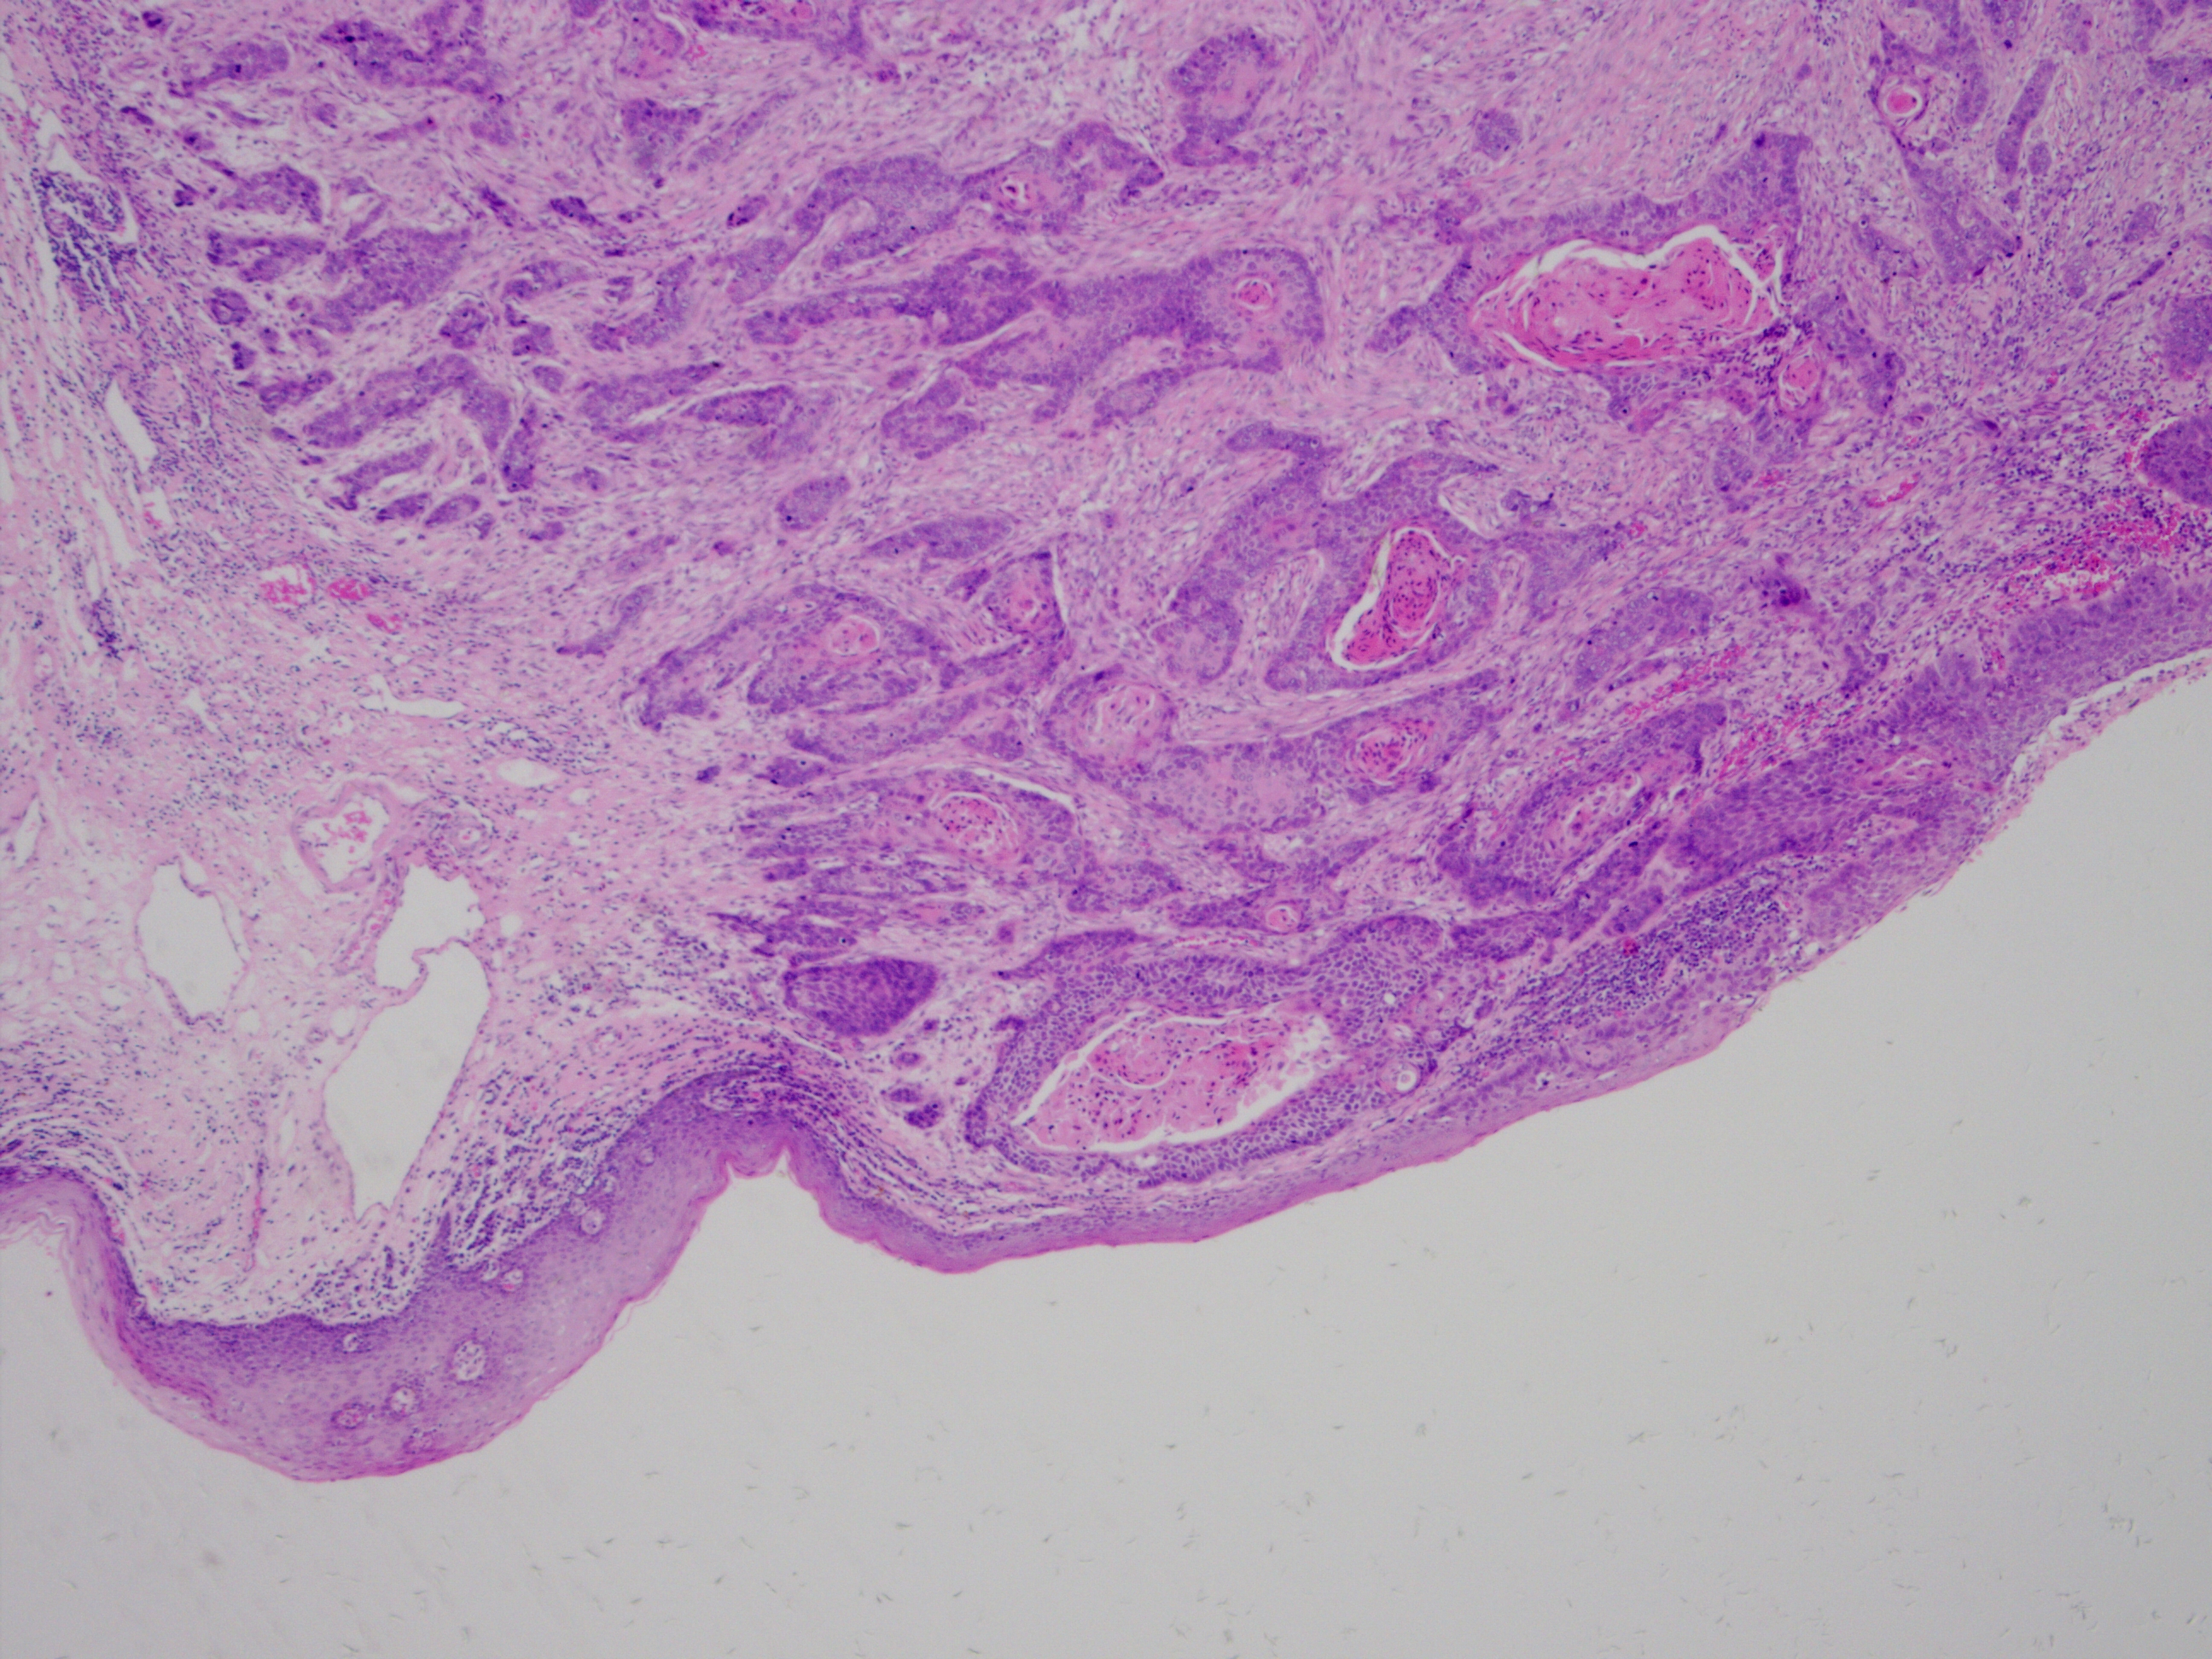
Figure 1. H&E, original magnification ×40.
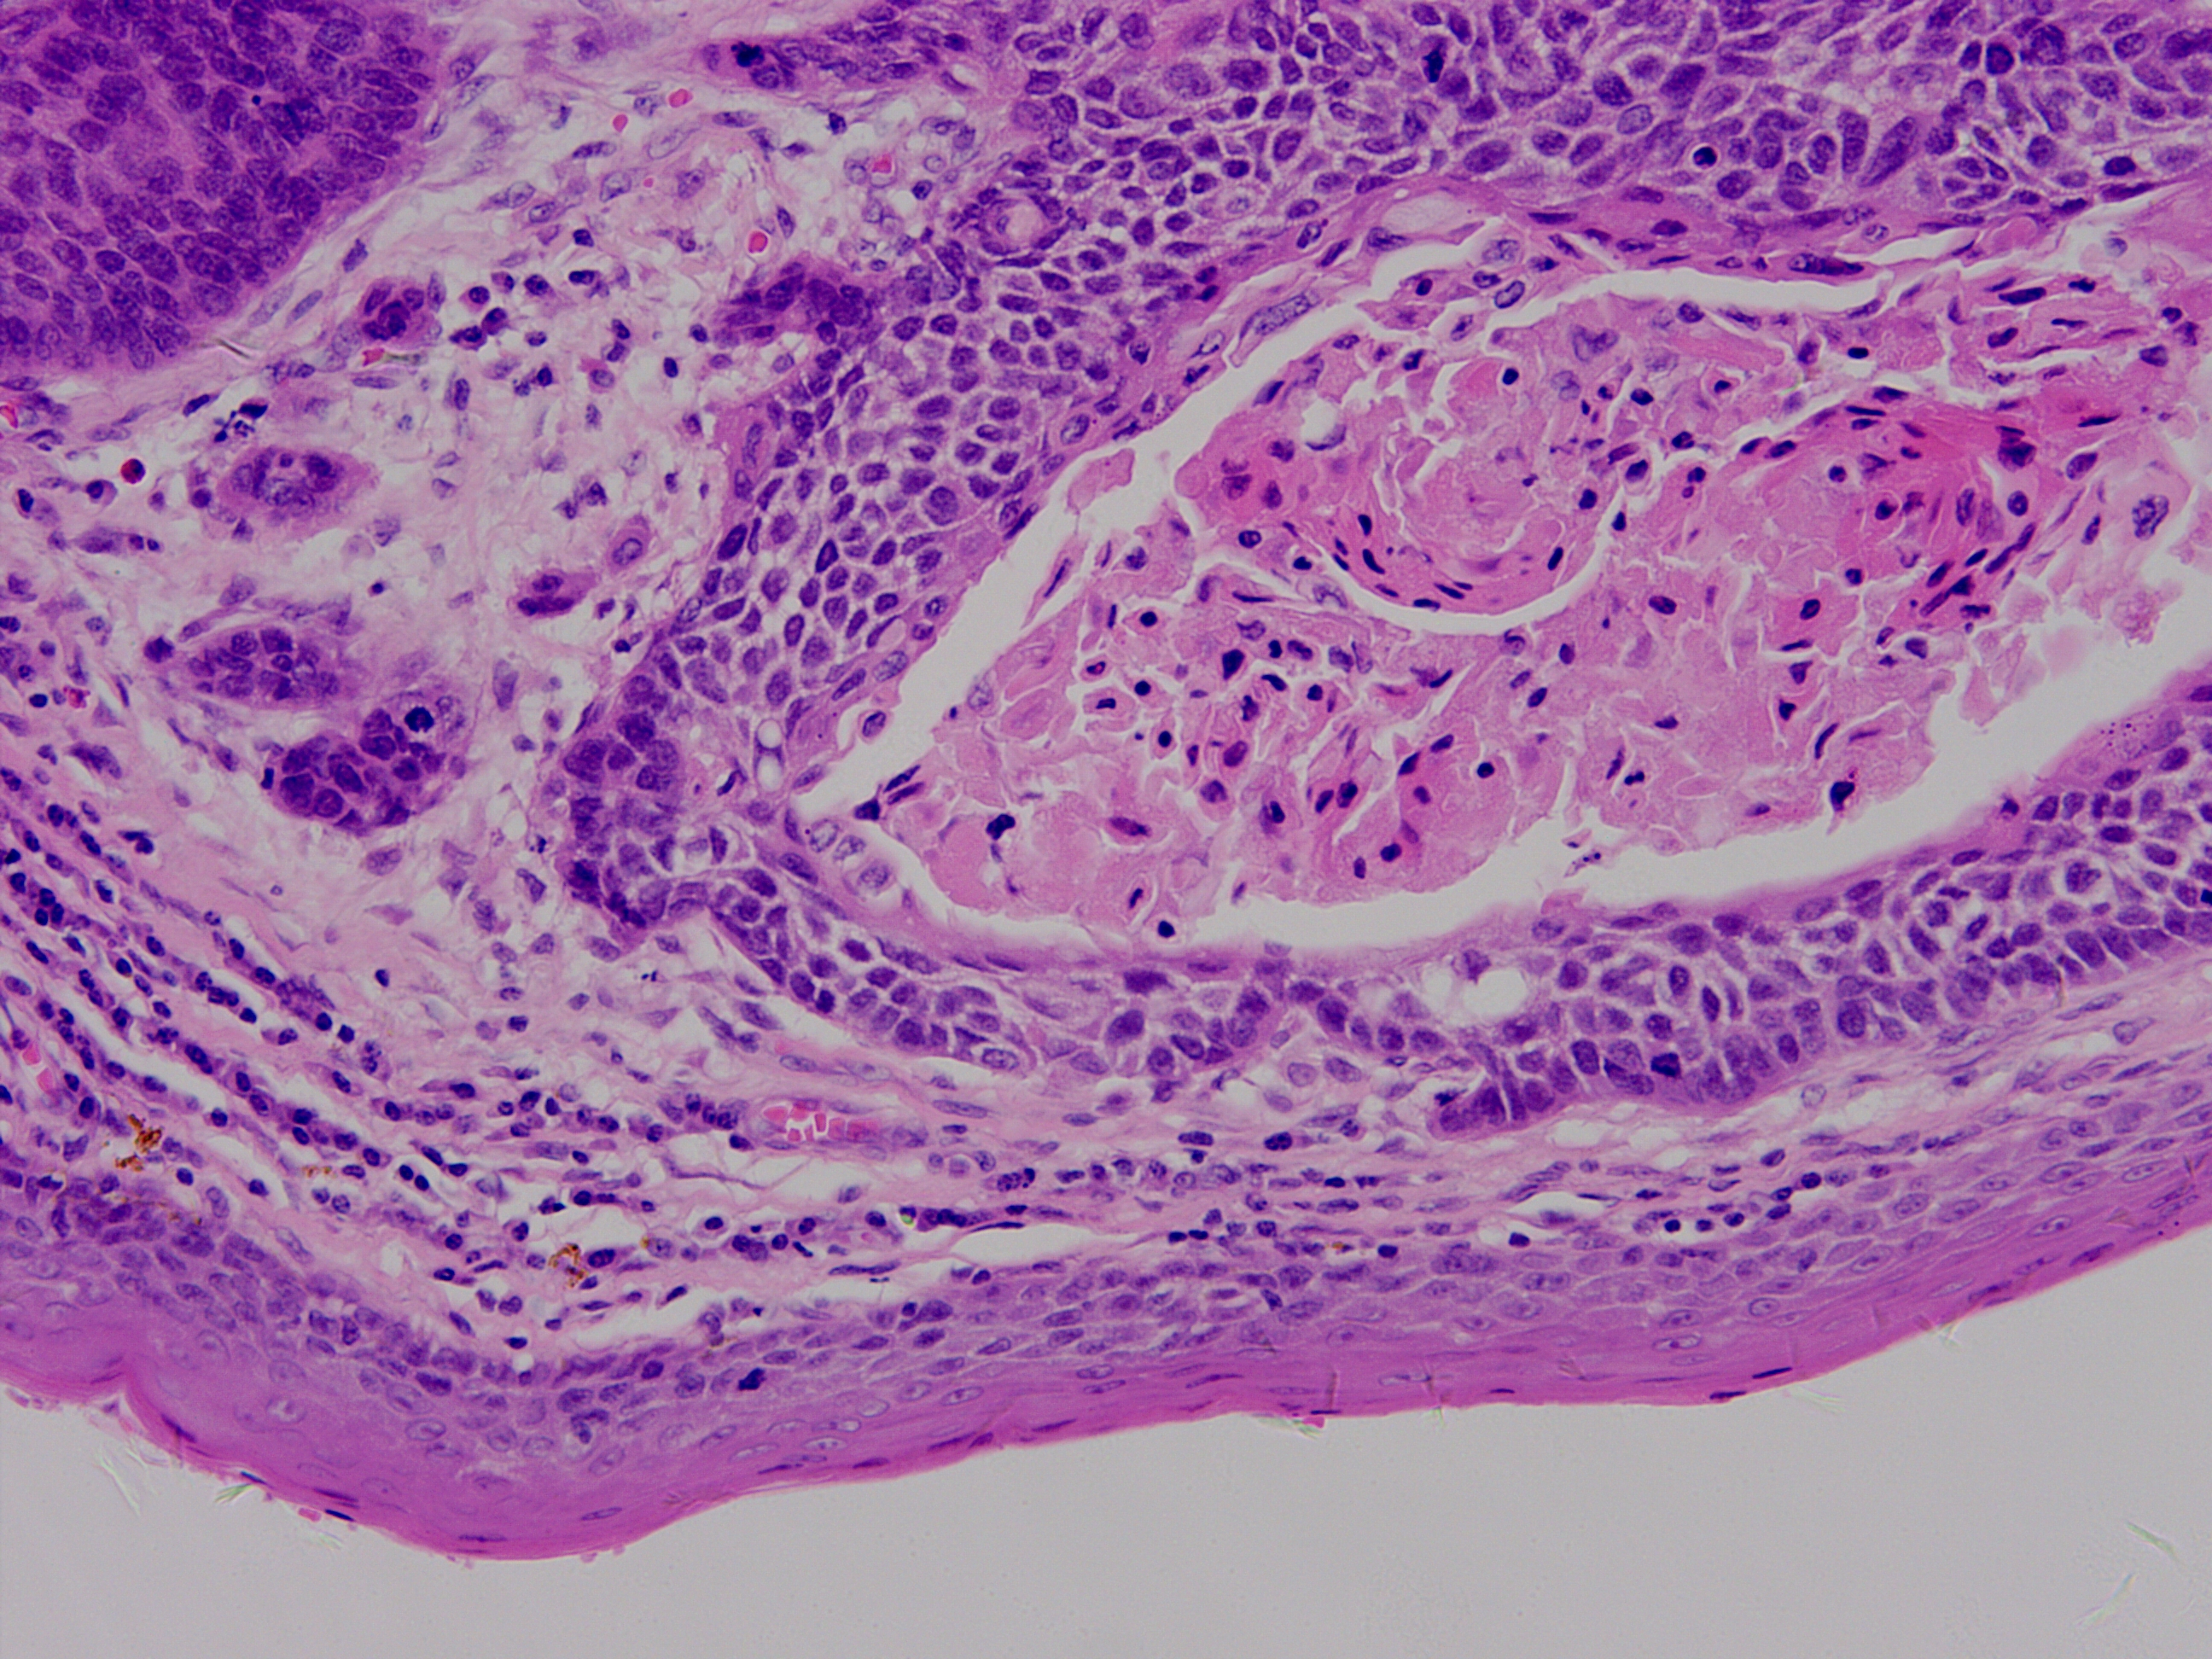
Figure 2. H&E, original magnification ×200.
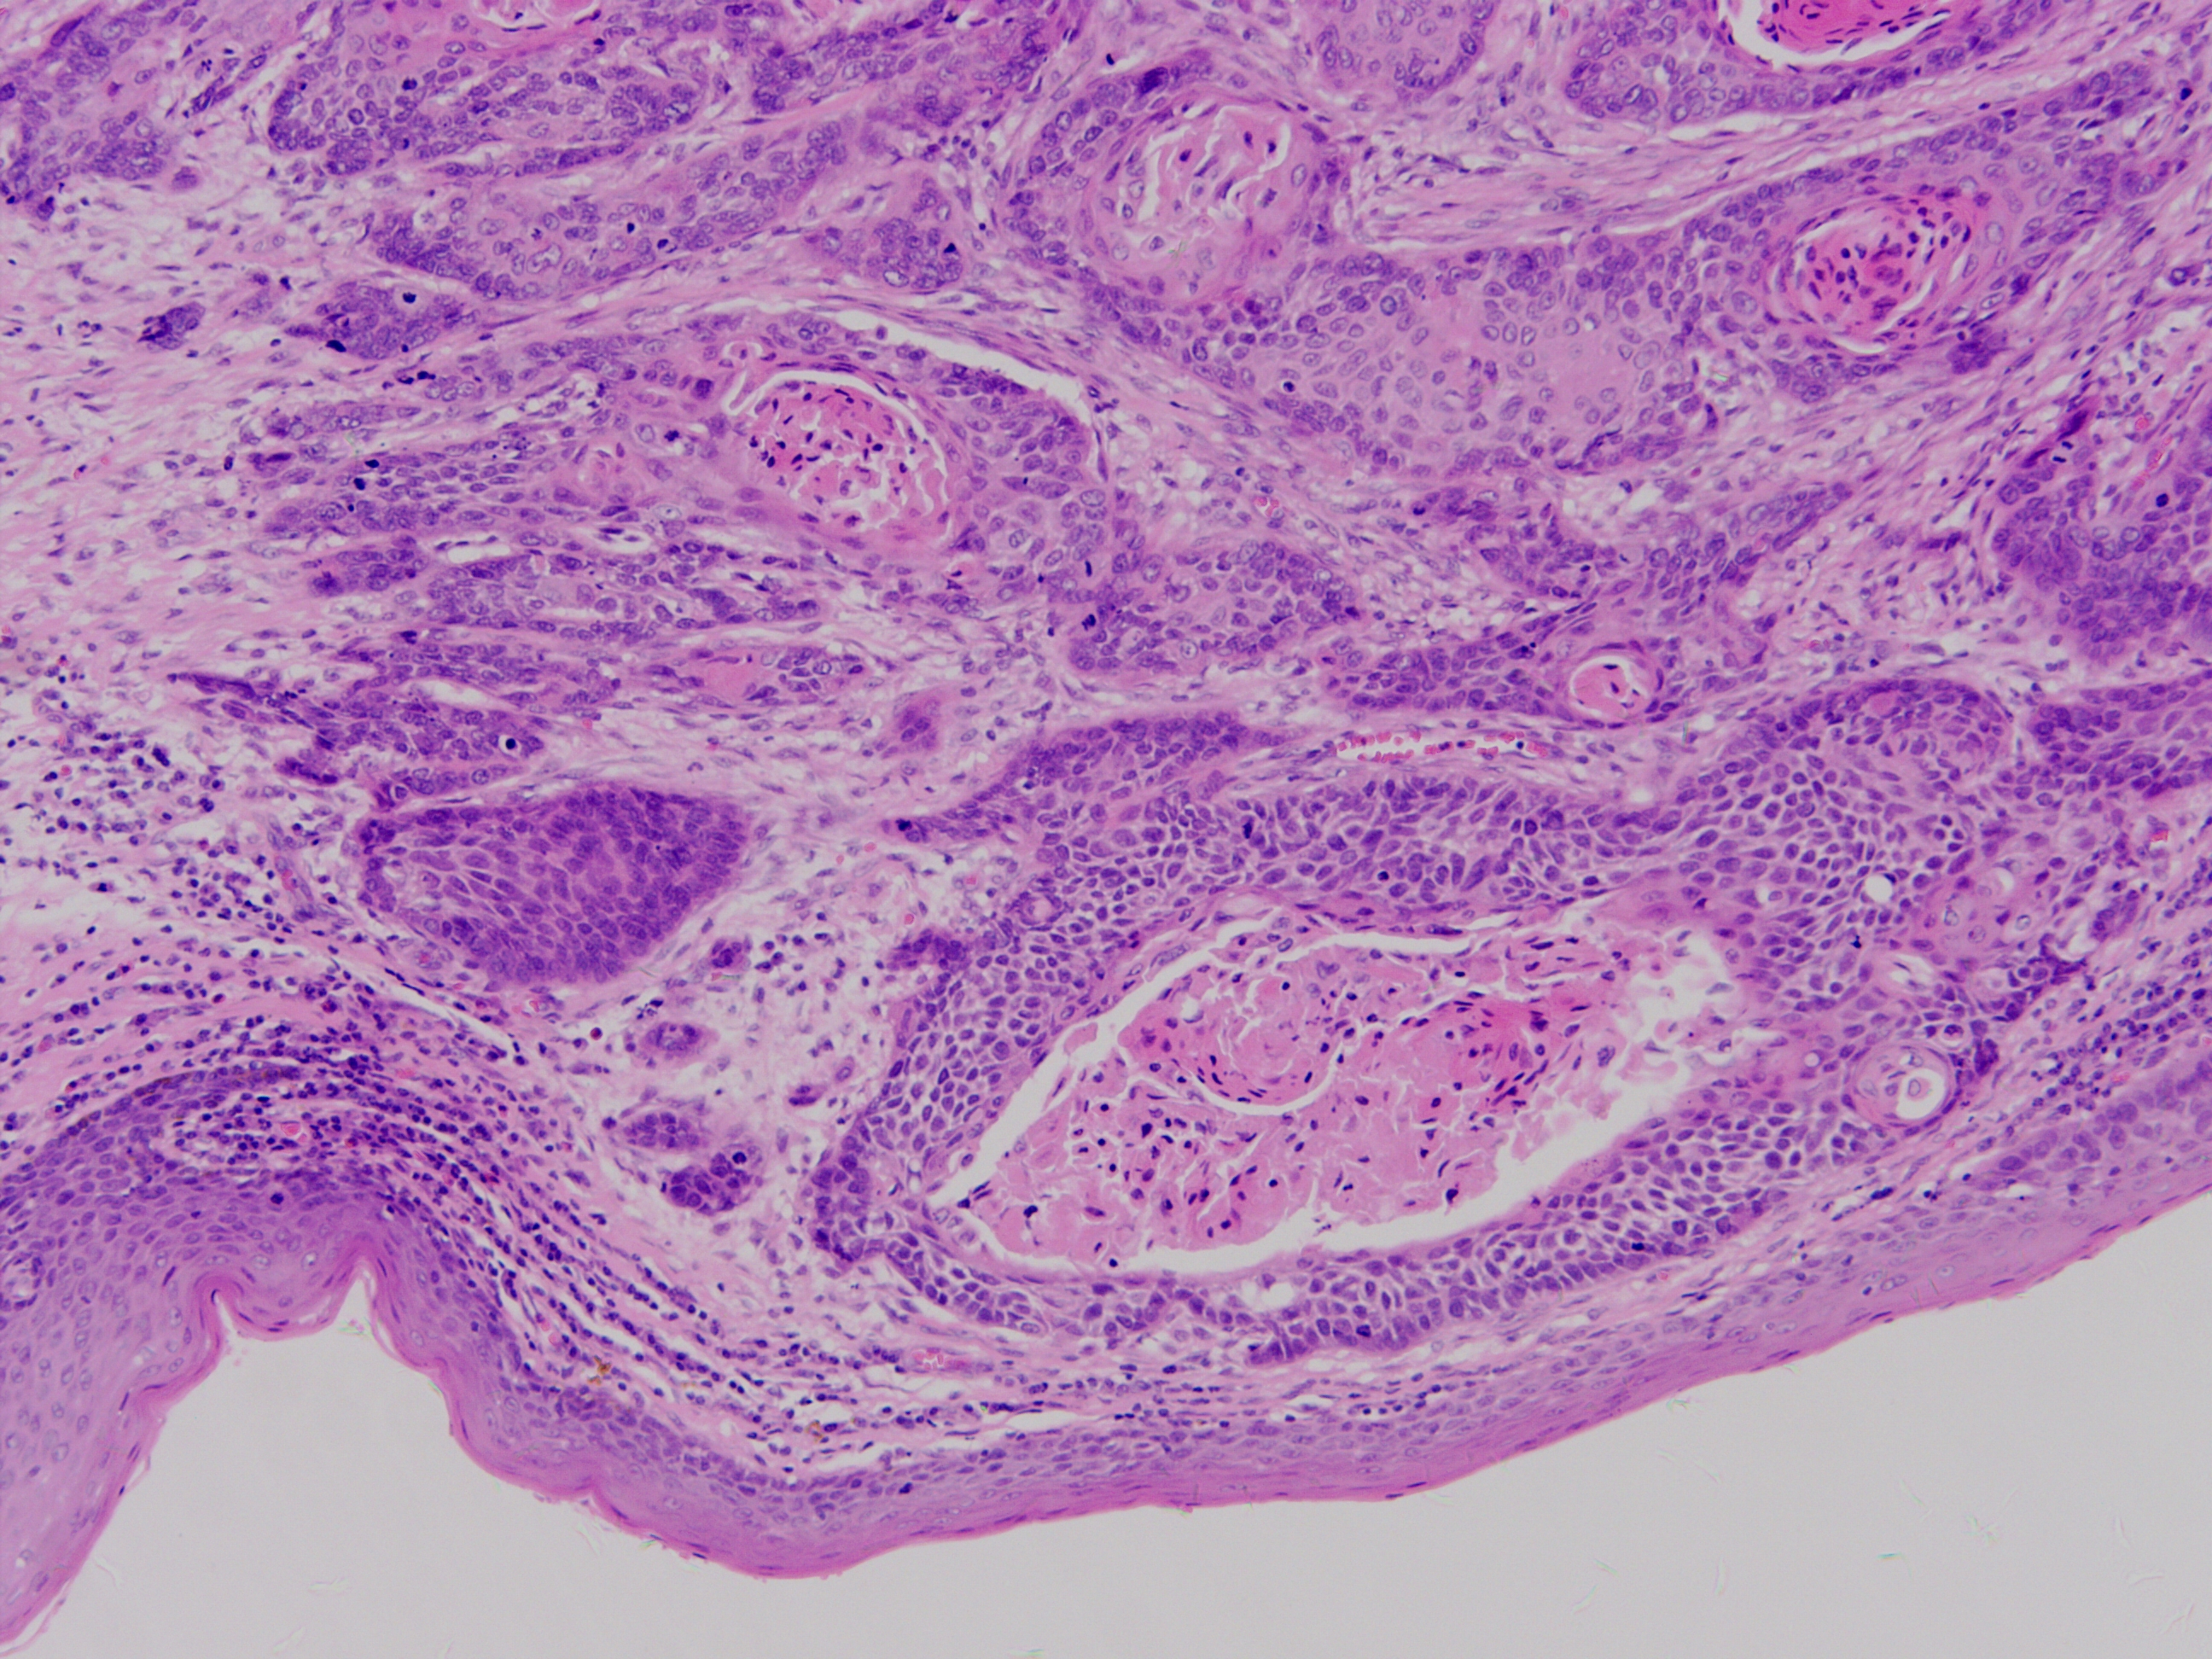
Figure 3. H&E, original magnification ×100.
Light microscopy, hematoxylin and eosin stain, tissue from the tongue. In view is the tumor.
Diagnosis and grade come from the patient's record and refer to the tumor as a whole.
The diagnosis is oral squamous cell carcinoma, well differentiated.